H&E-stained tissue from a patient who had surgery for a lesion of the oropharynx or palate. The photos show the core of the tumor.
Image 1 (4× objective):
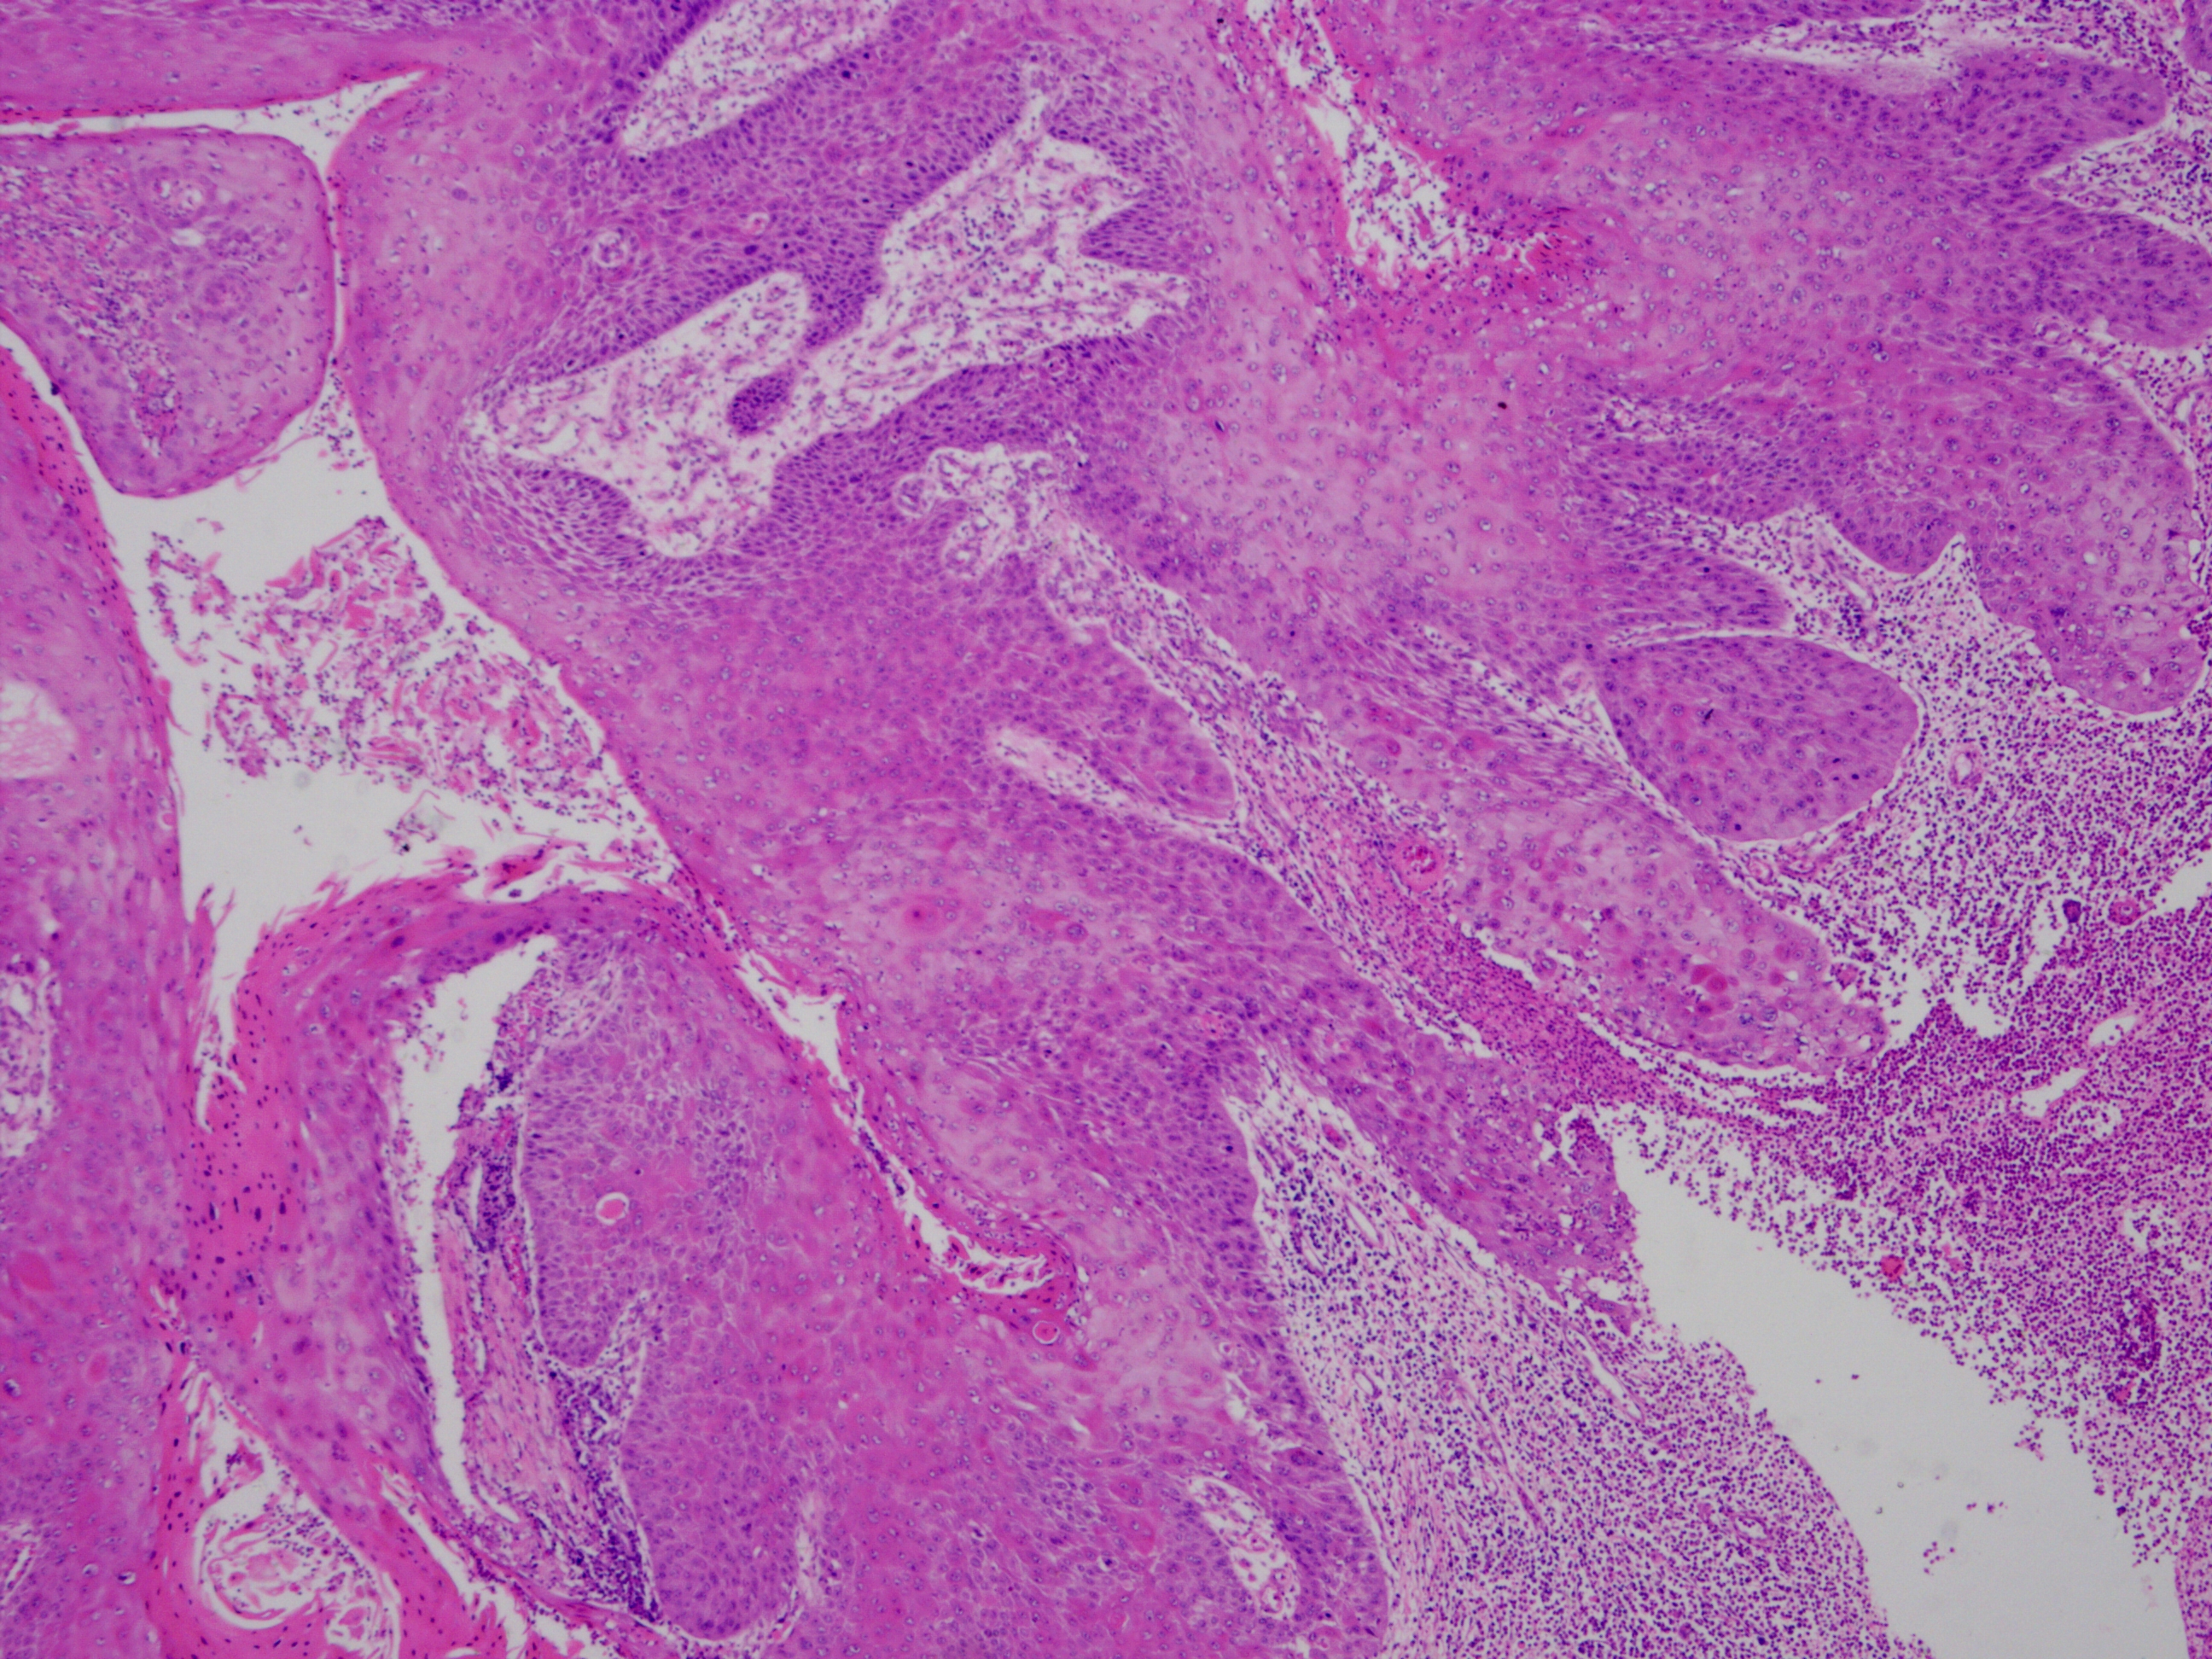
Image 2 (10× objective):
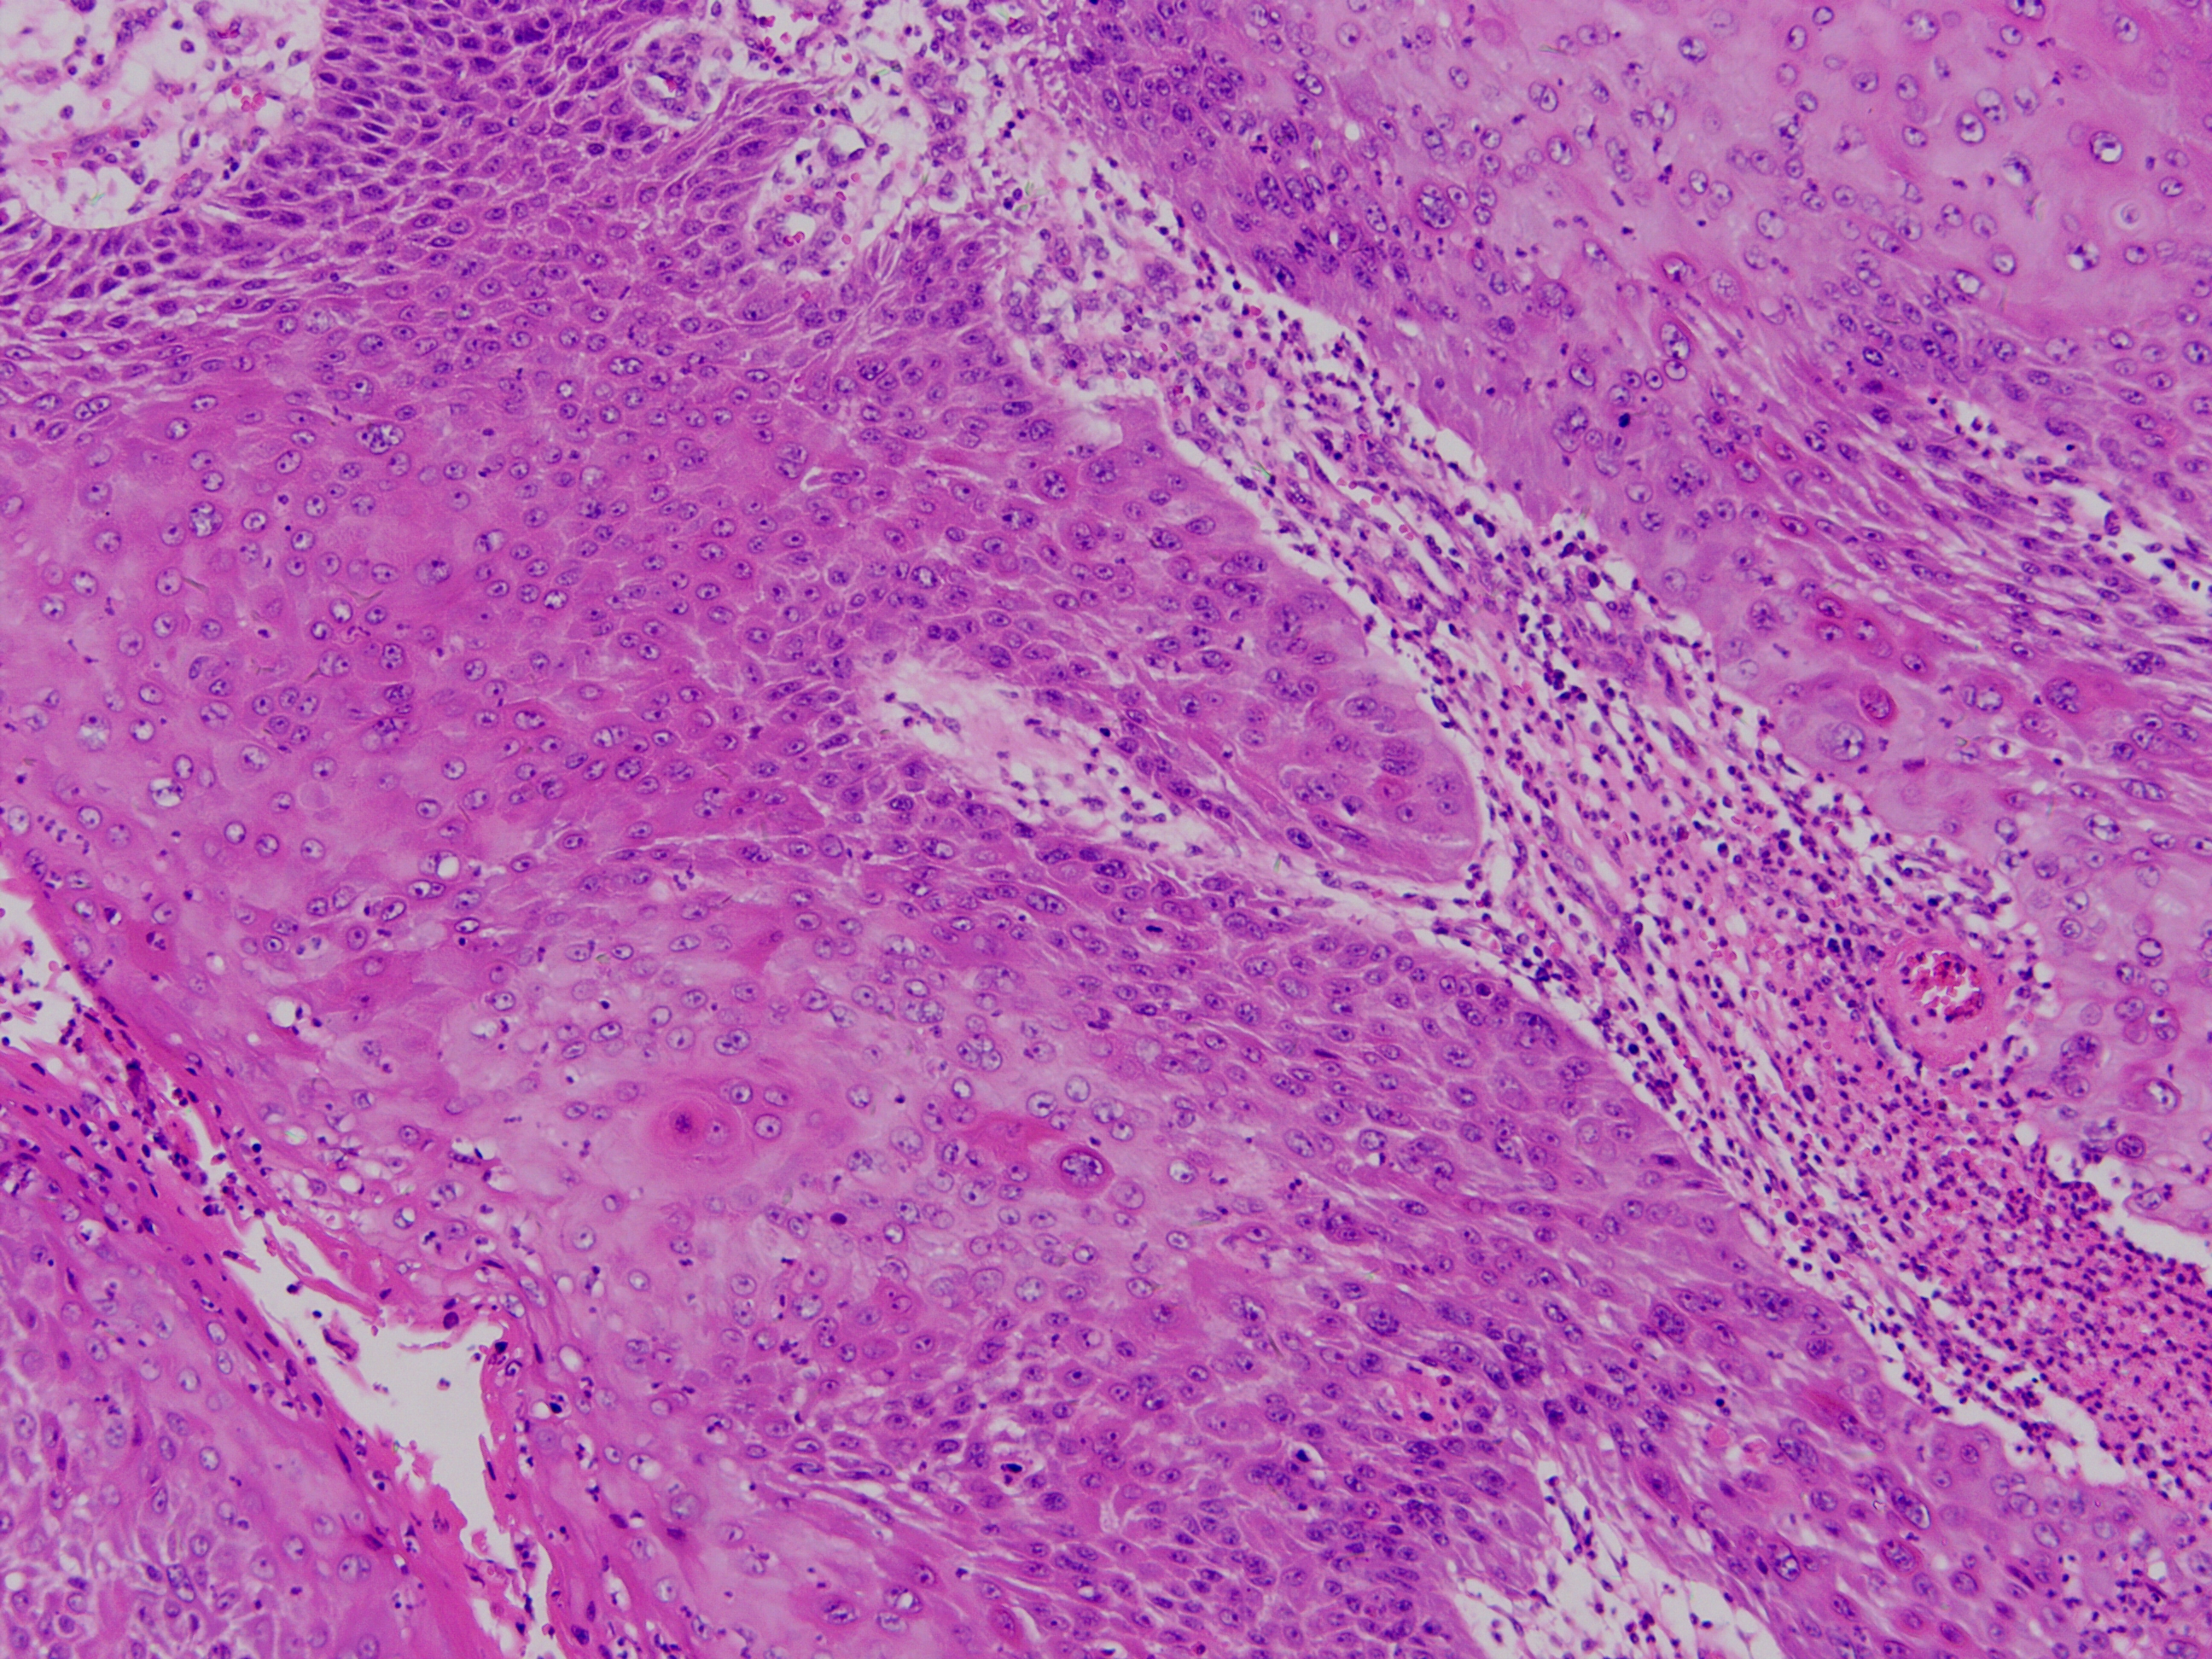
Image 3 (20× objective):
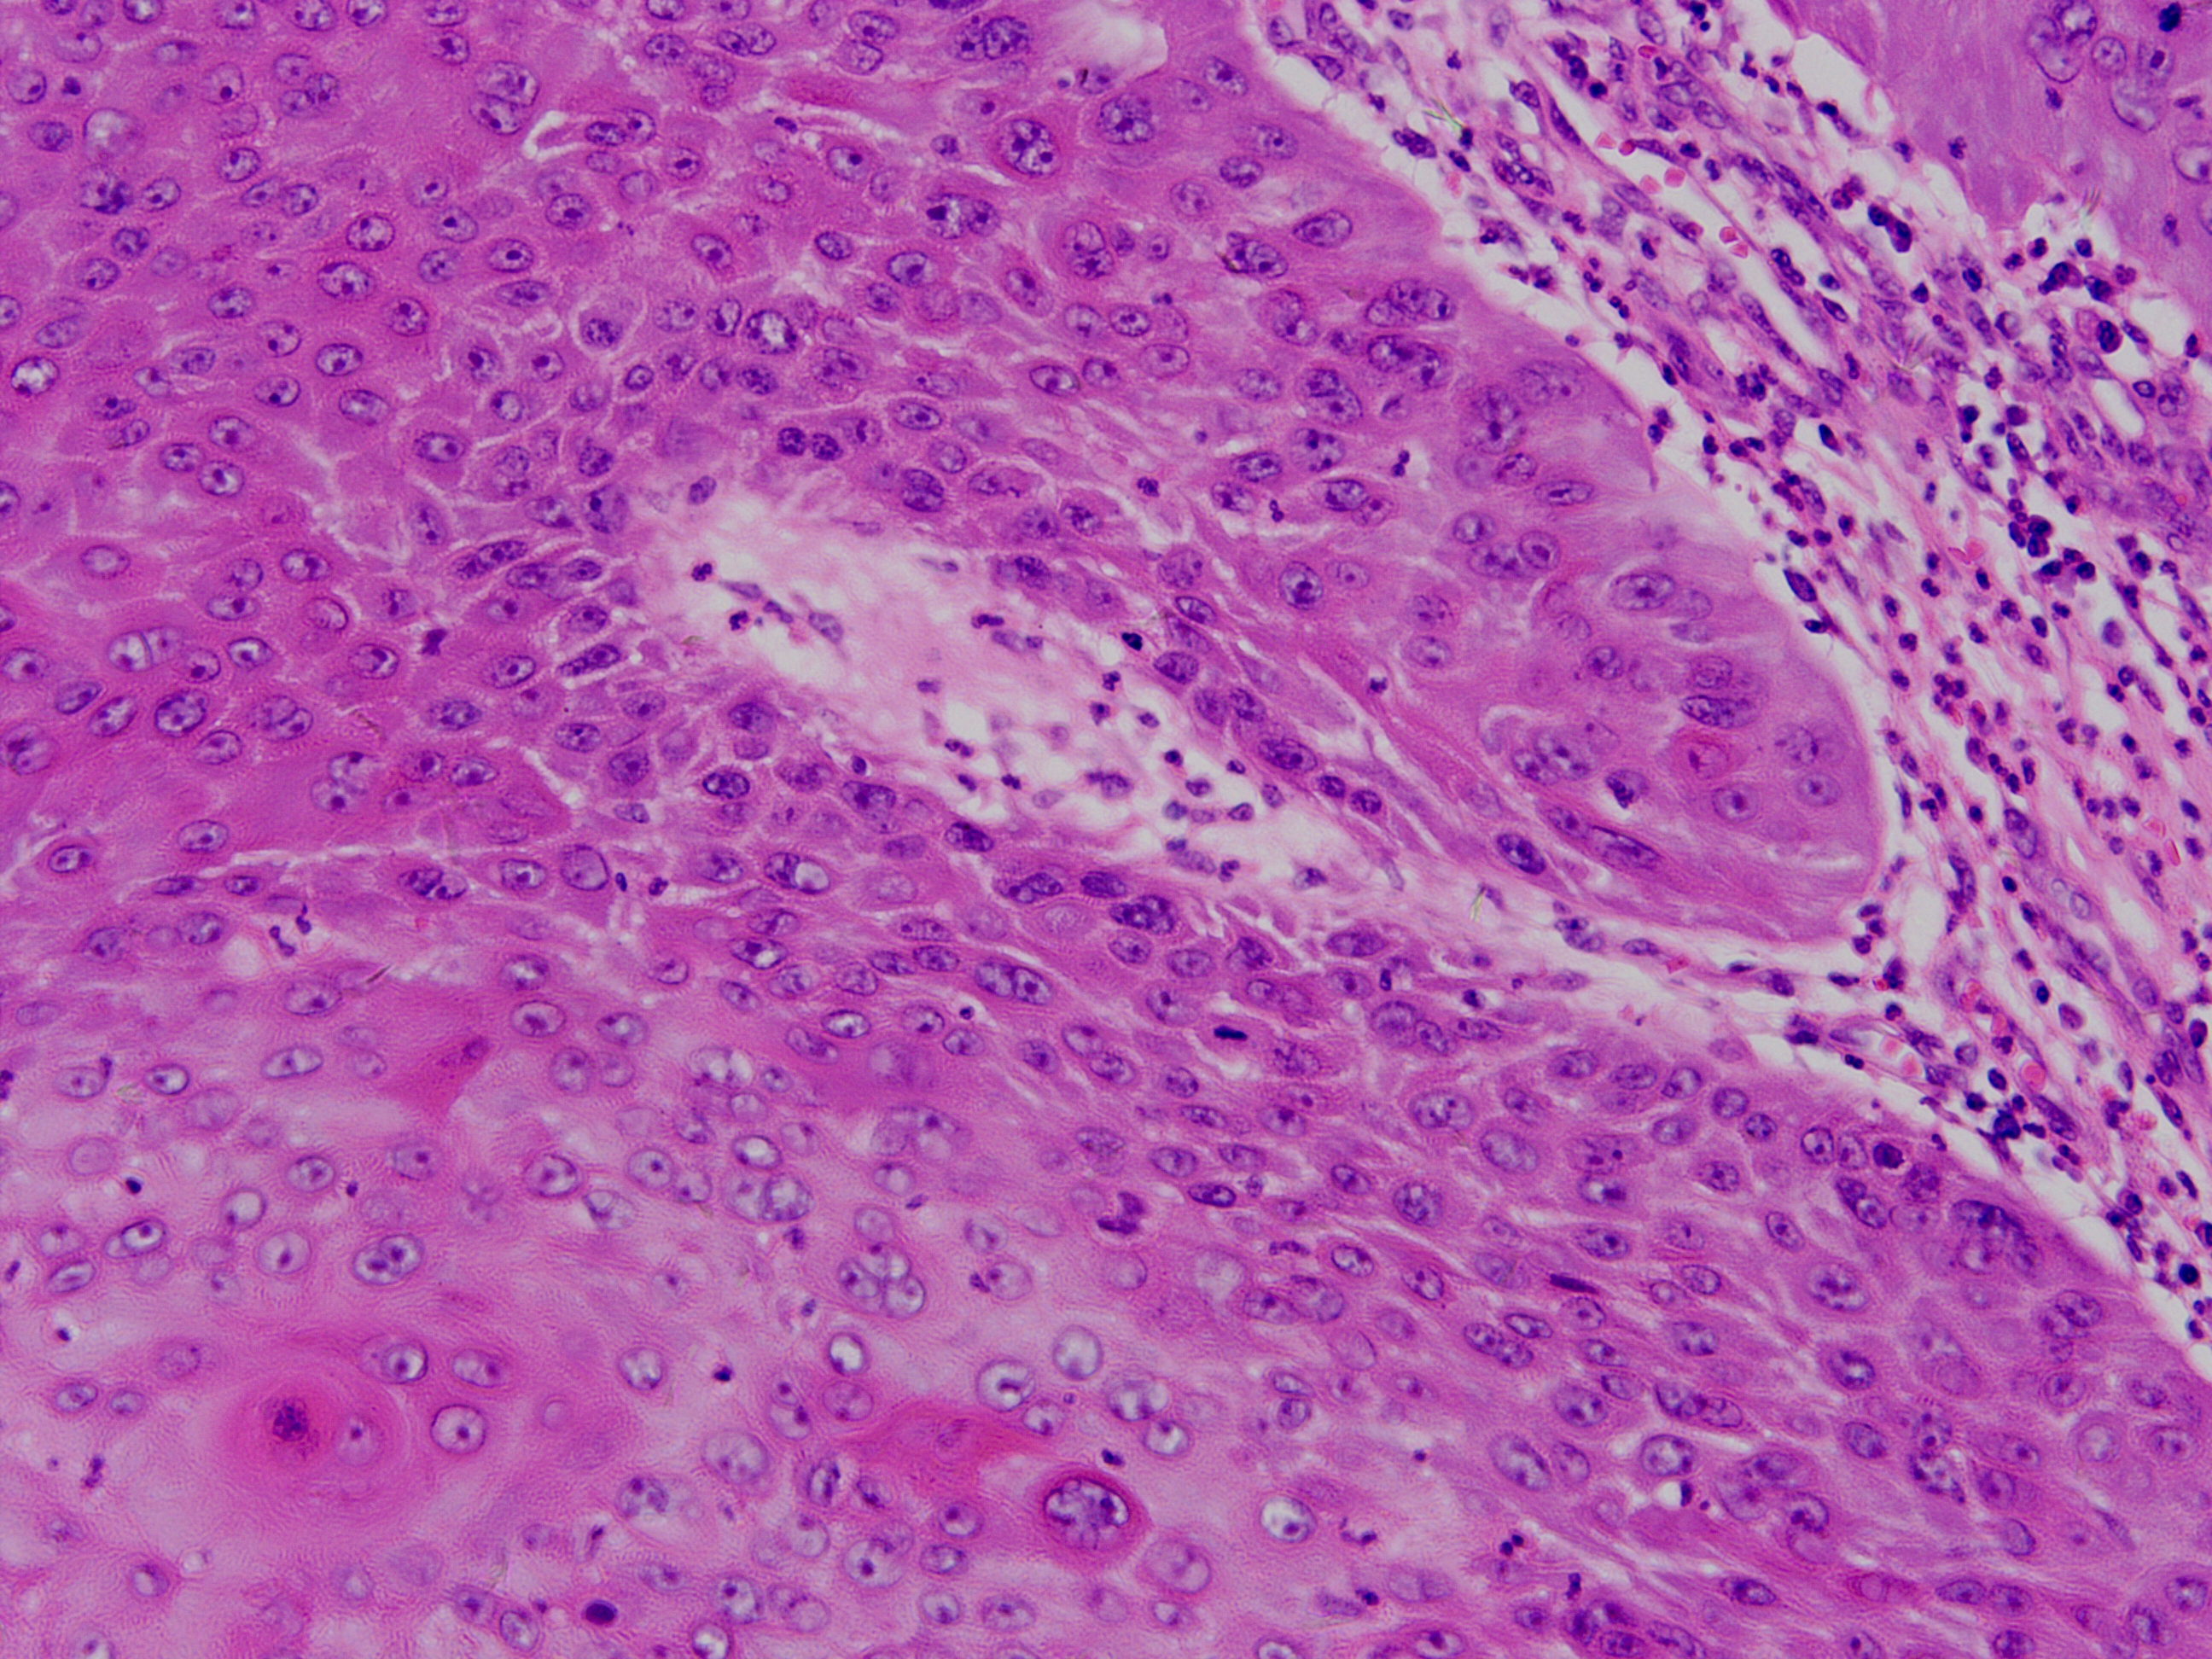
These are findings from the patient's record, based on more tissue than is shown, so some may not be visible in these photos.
The tumor was diagnosed as squamous cell carcinoma, well differentiated. No evidence of vascular invasion, perineural invasion or metastasis to head and neck lymph nodes is recorded. The resection margin was negative.